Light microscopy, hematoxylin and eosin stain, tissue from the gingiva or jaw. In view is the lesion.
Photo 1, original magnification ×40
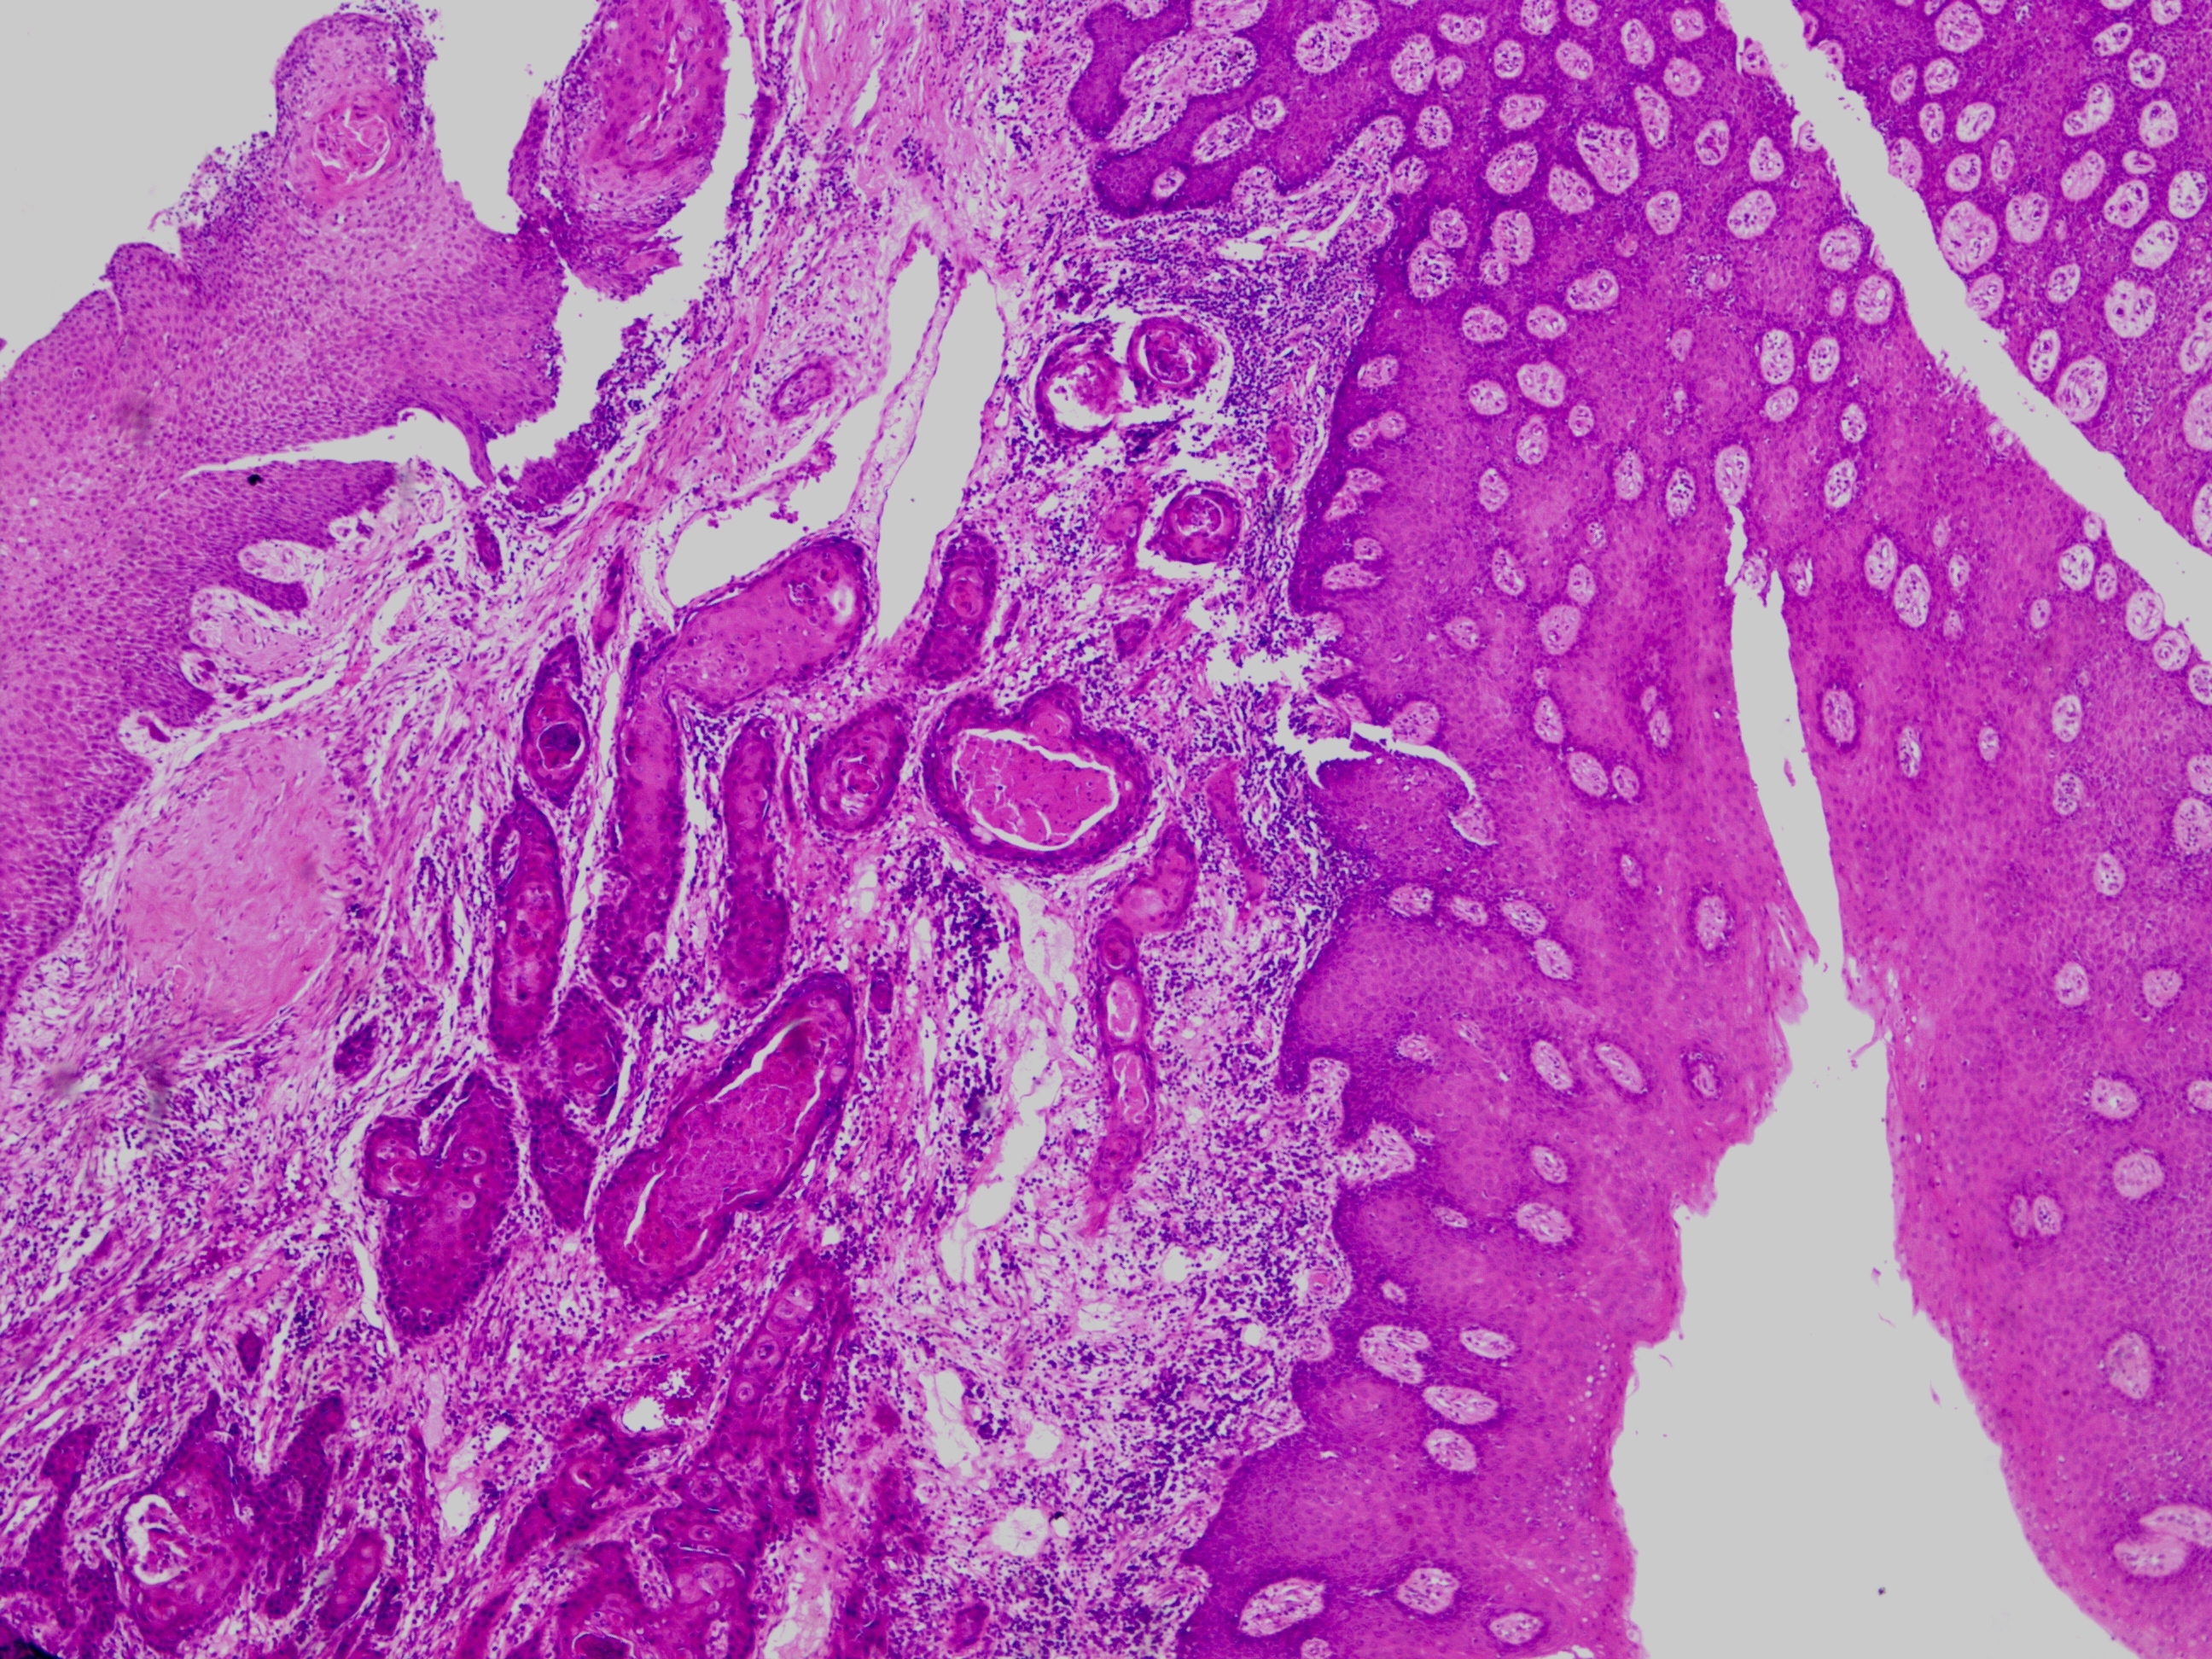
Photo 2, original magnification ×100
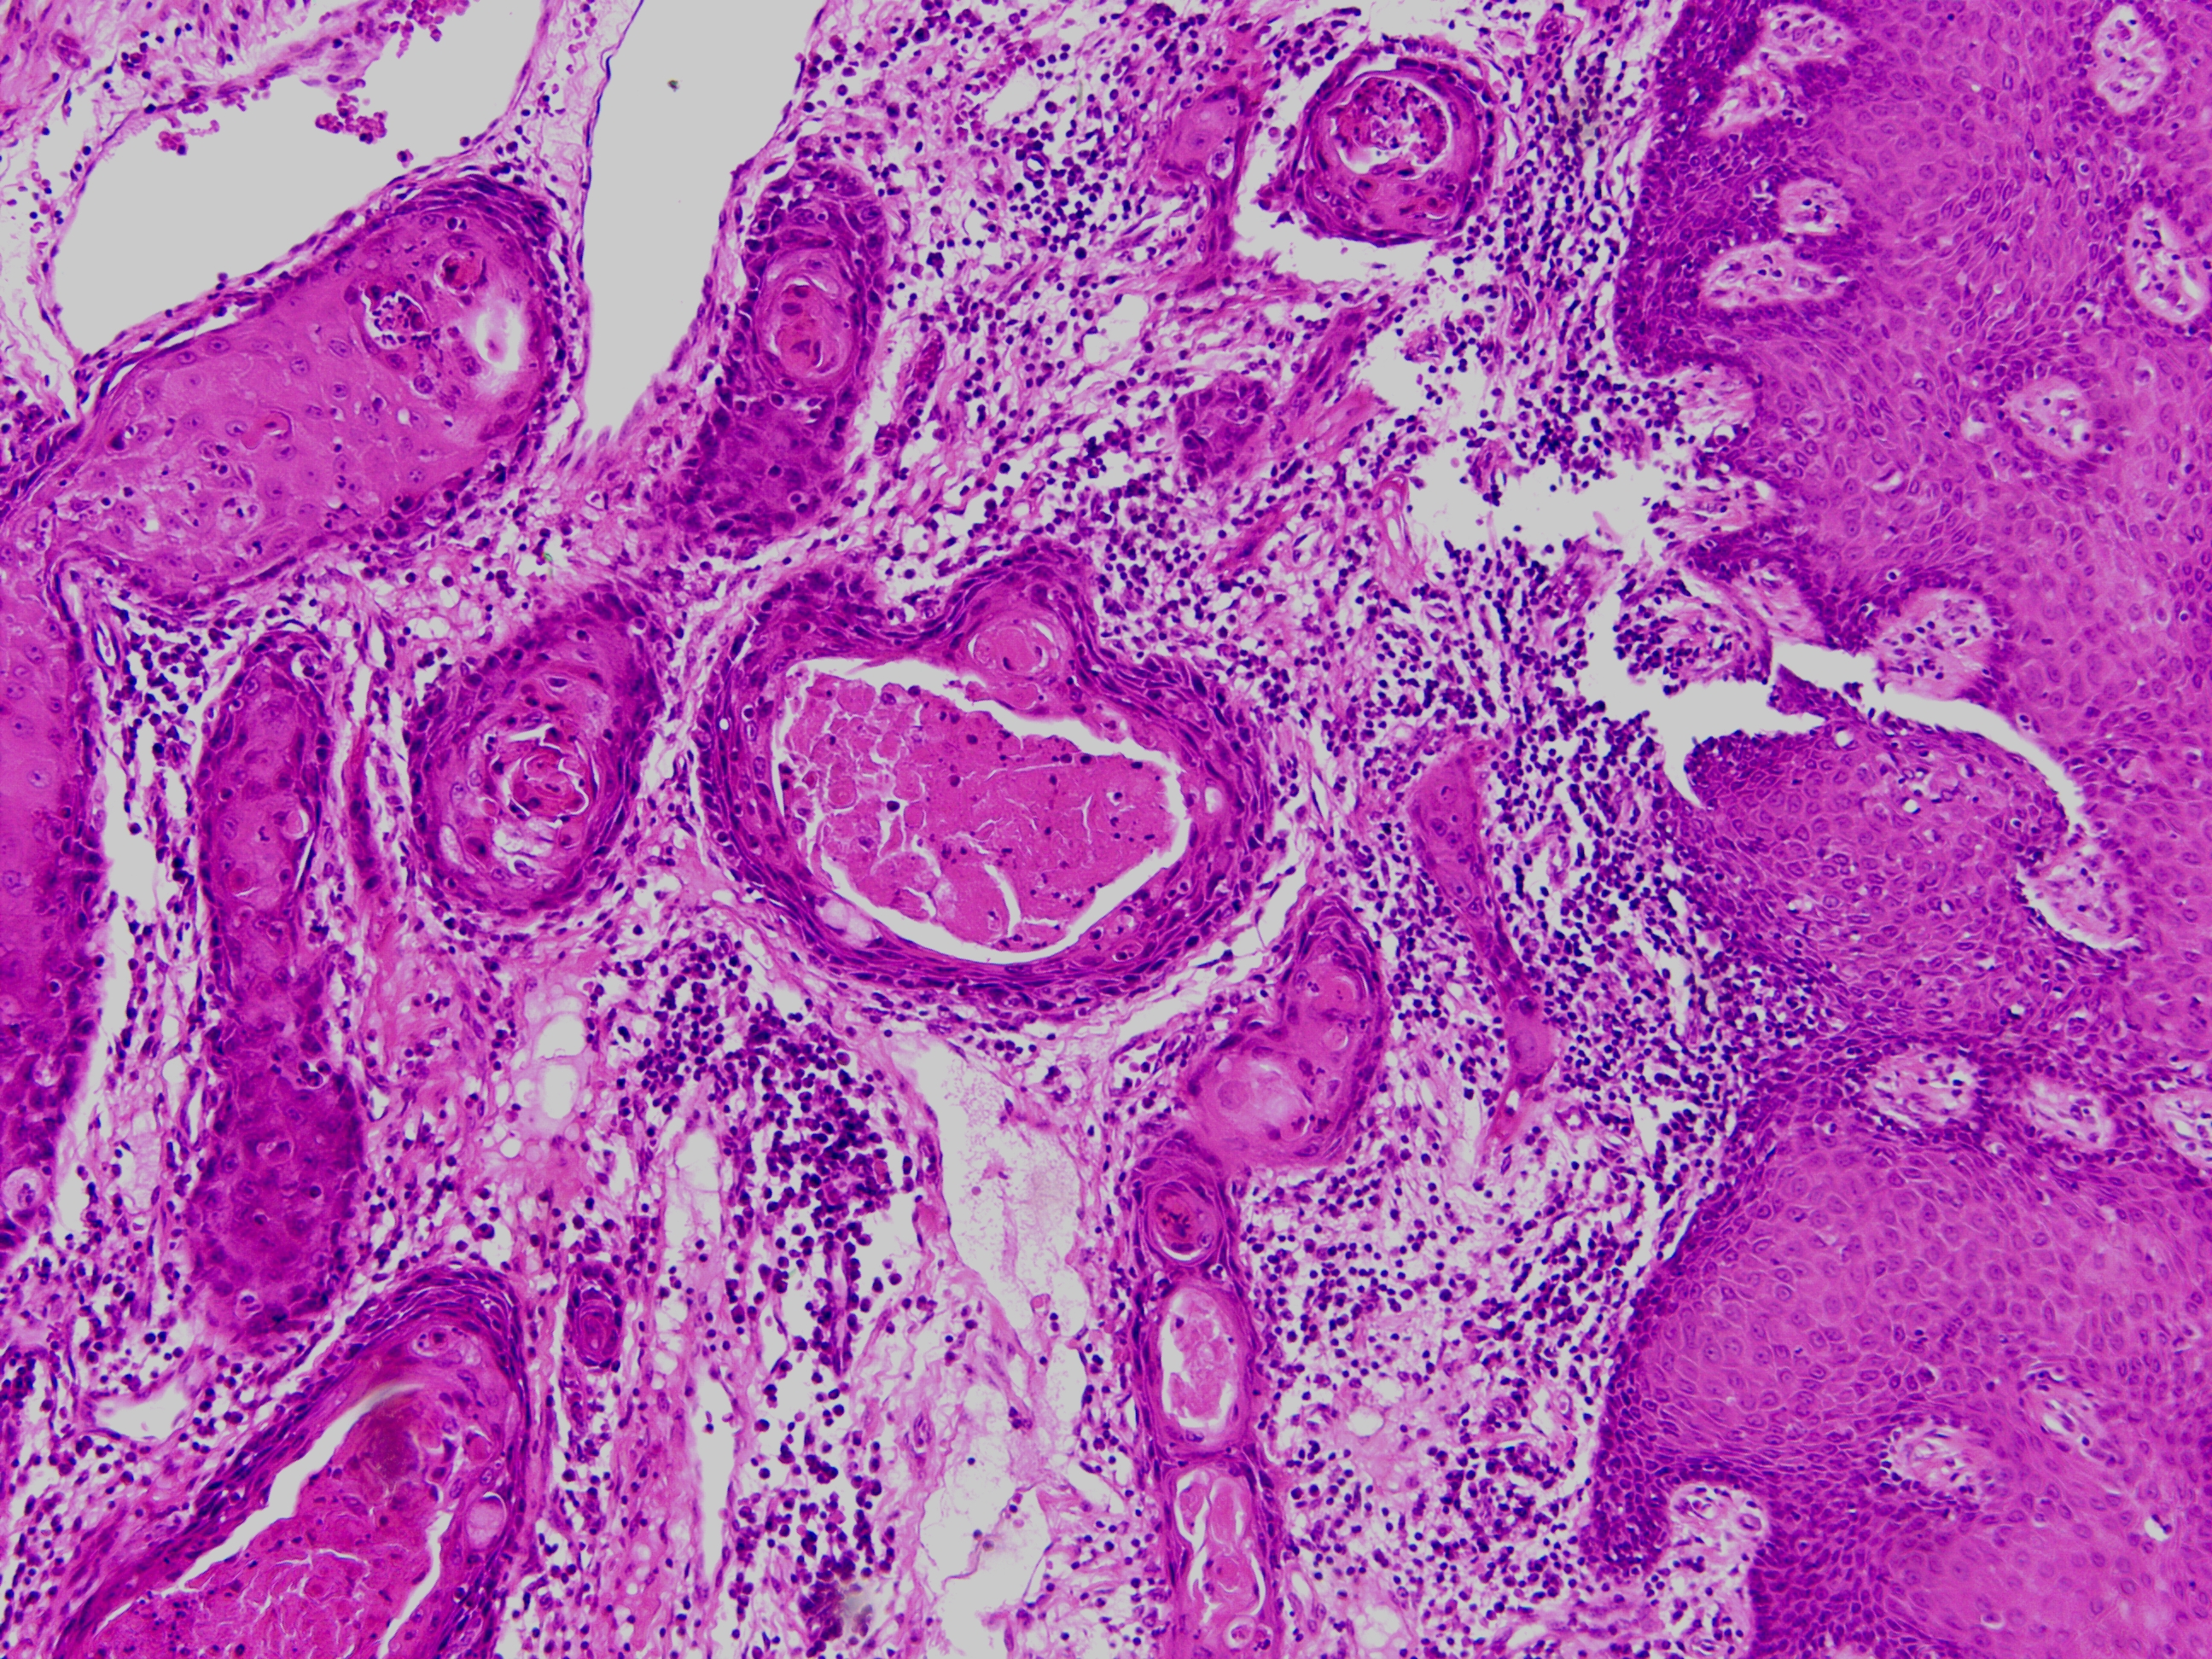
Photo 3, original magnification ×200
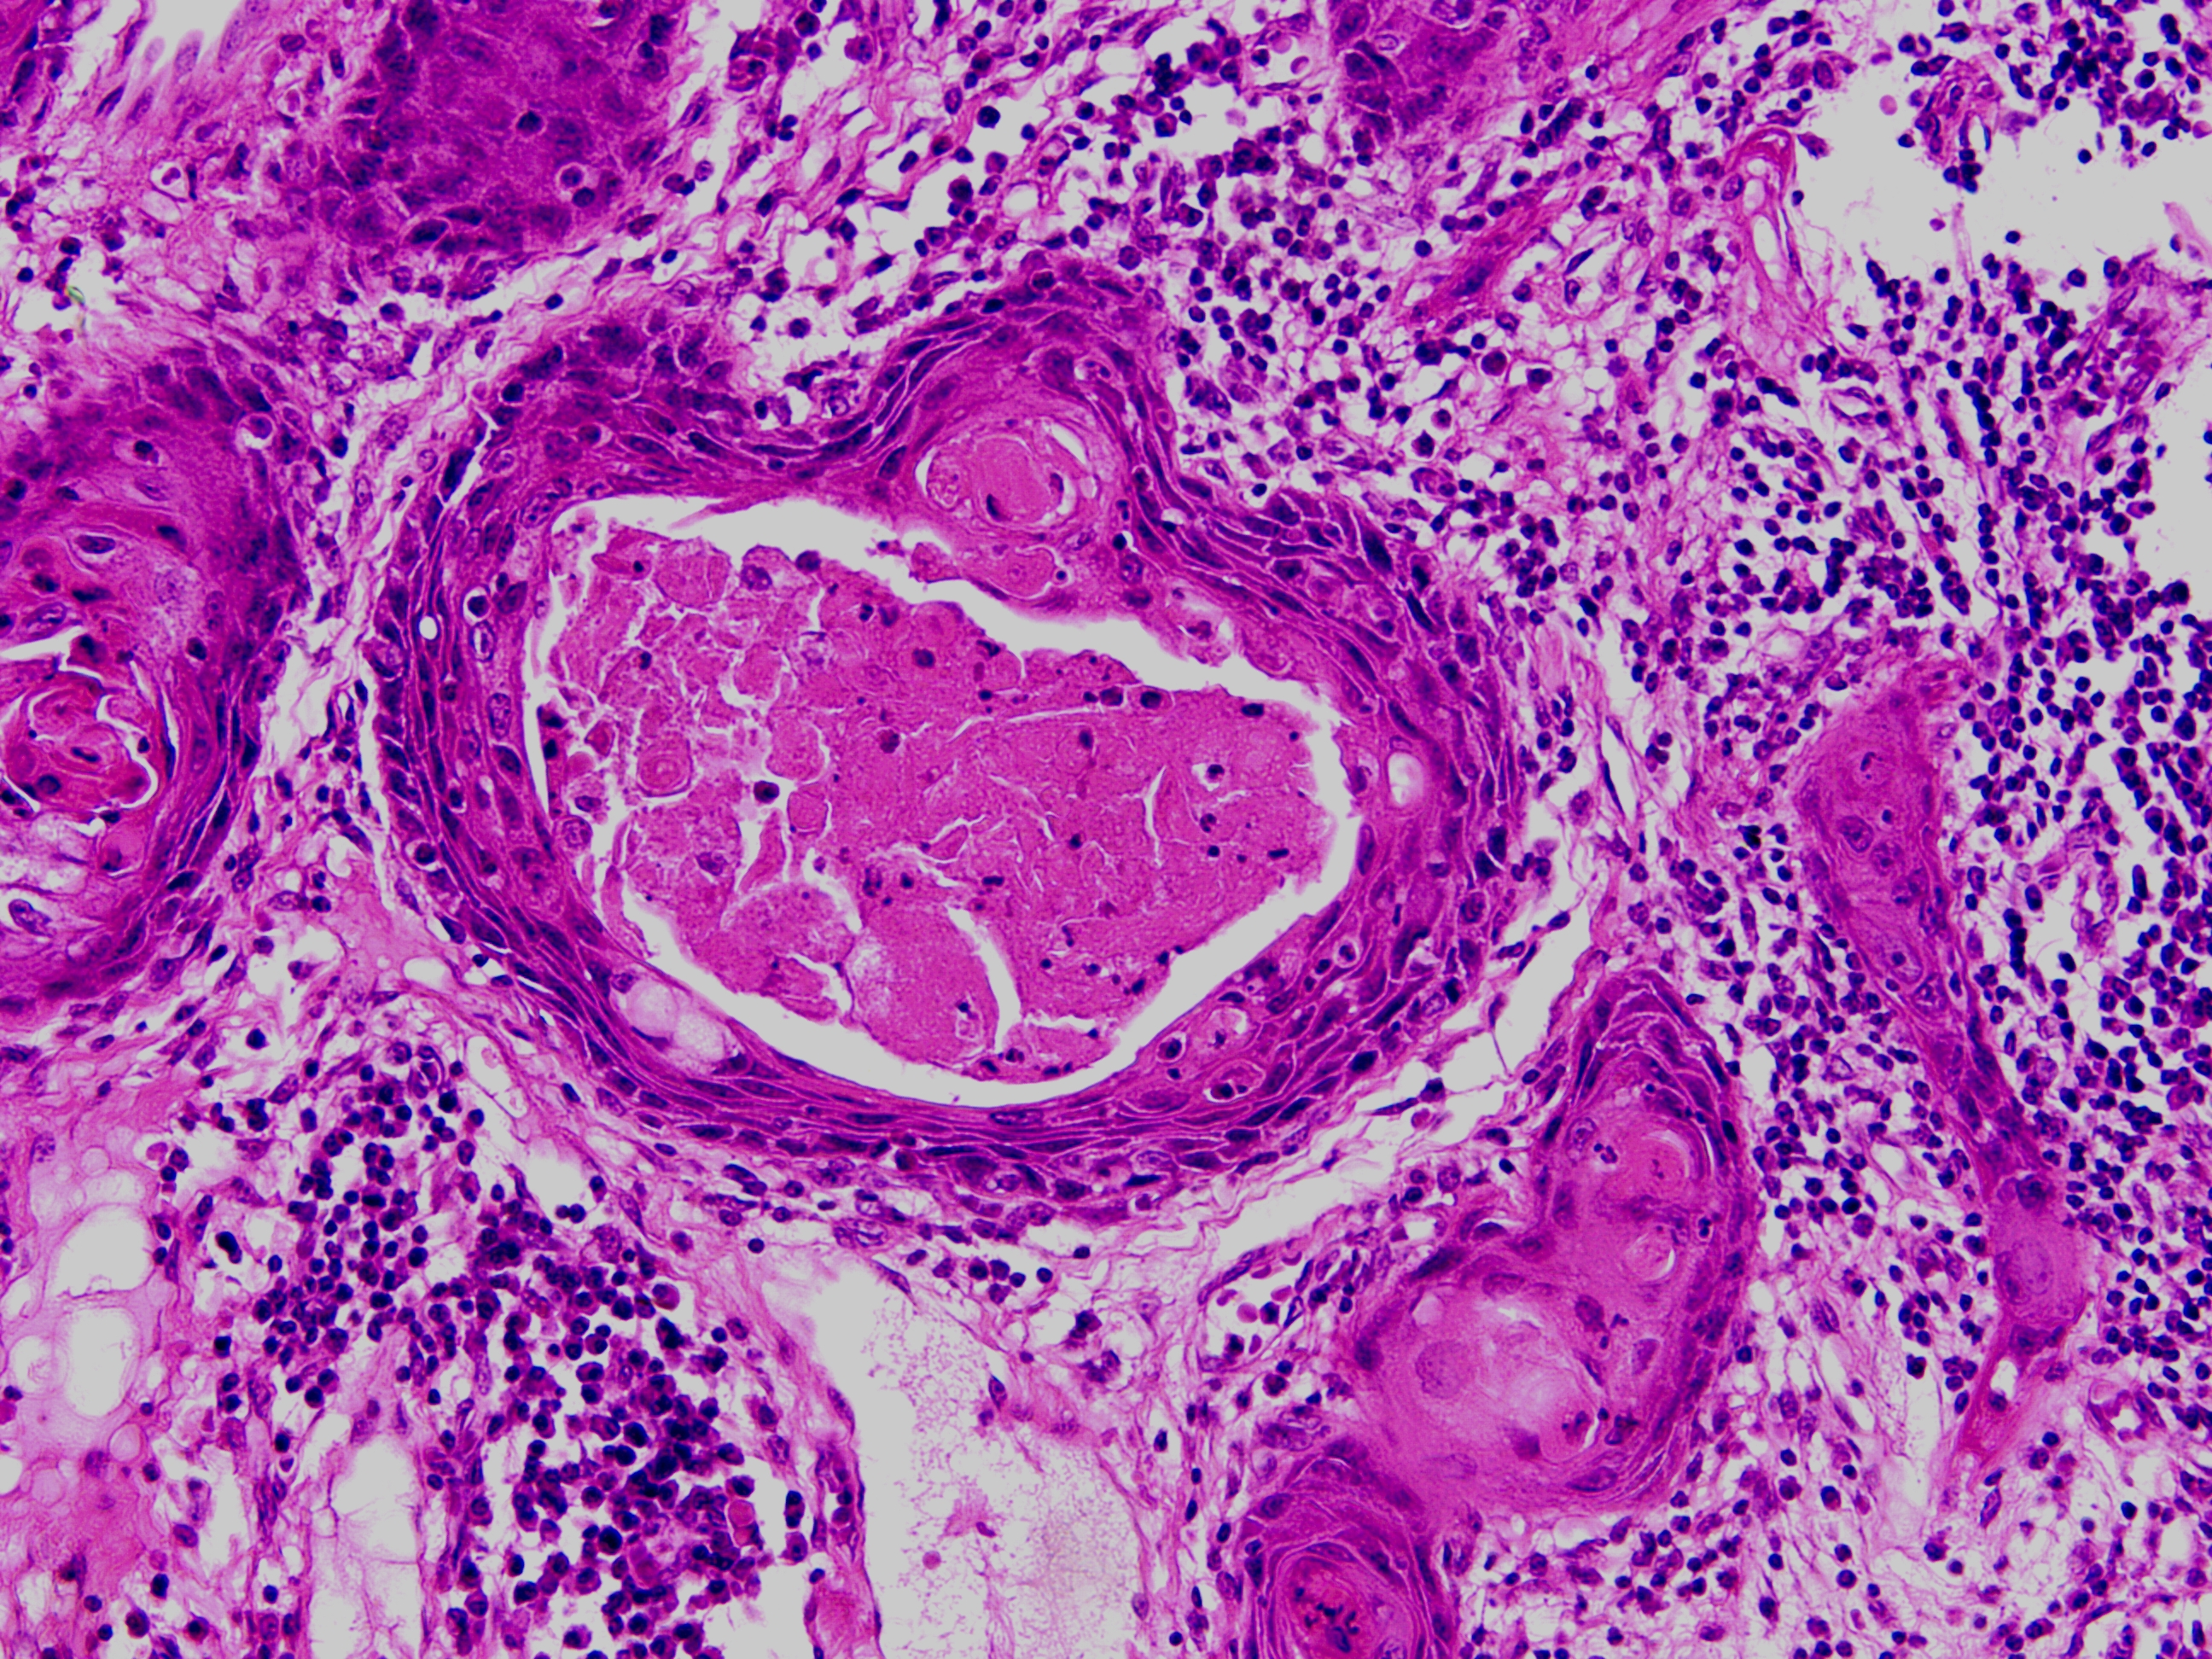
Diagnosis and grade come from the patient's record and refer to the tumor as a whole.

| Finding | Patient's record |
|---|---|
| Diagnosis | squamous cell carcinoma |
| Tumor differentiation | moderately differentiated |